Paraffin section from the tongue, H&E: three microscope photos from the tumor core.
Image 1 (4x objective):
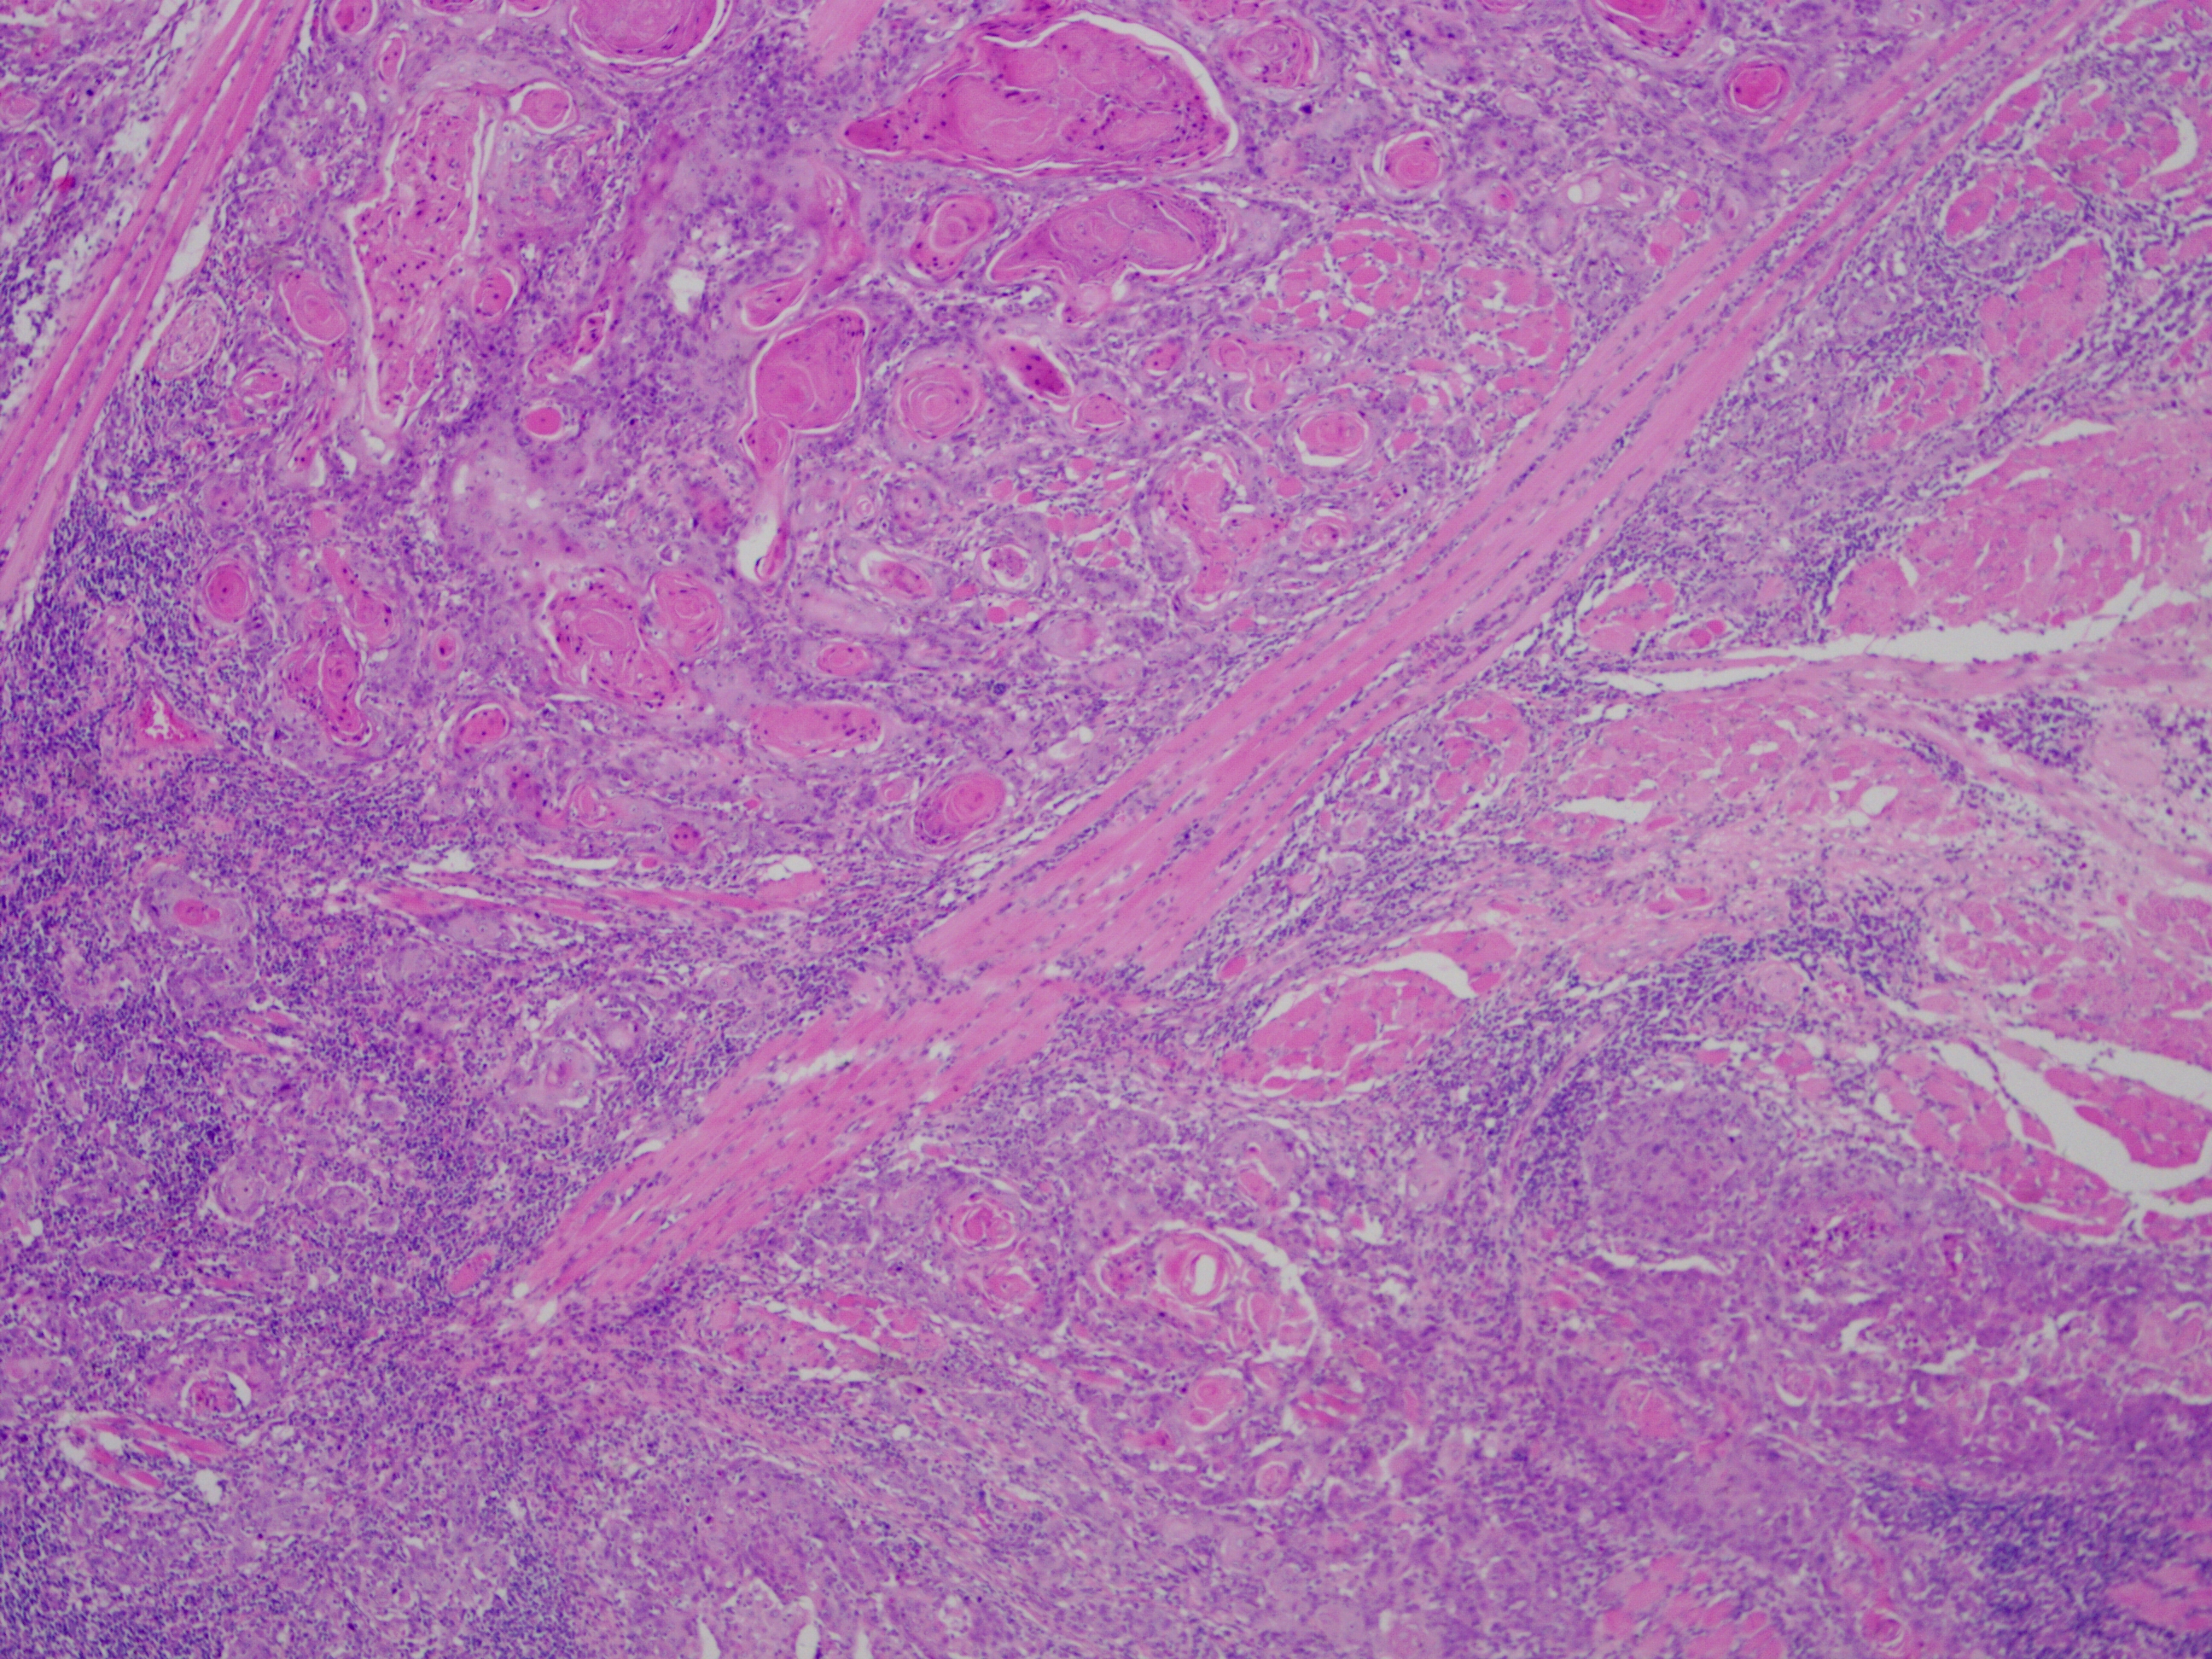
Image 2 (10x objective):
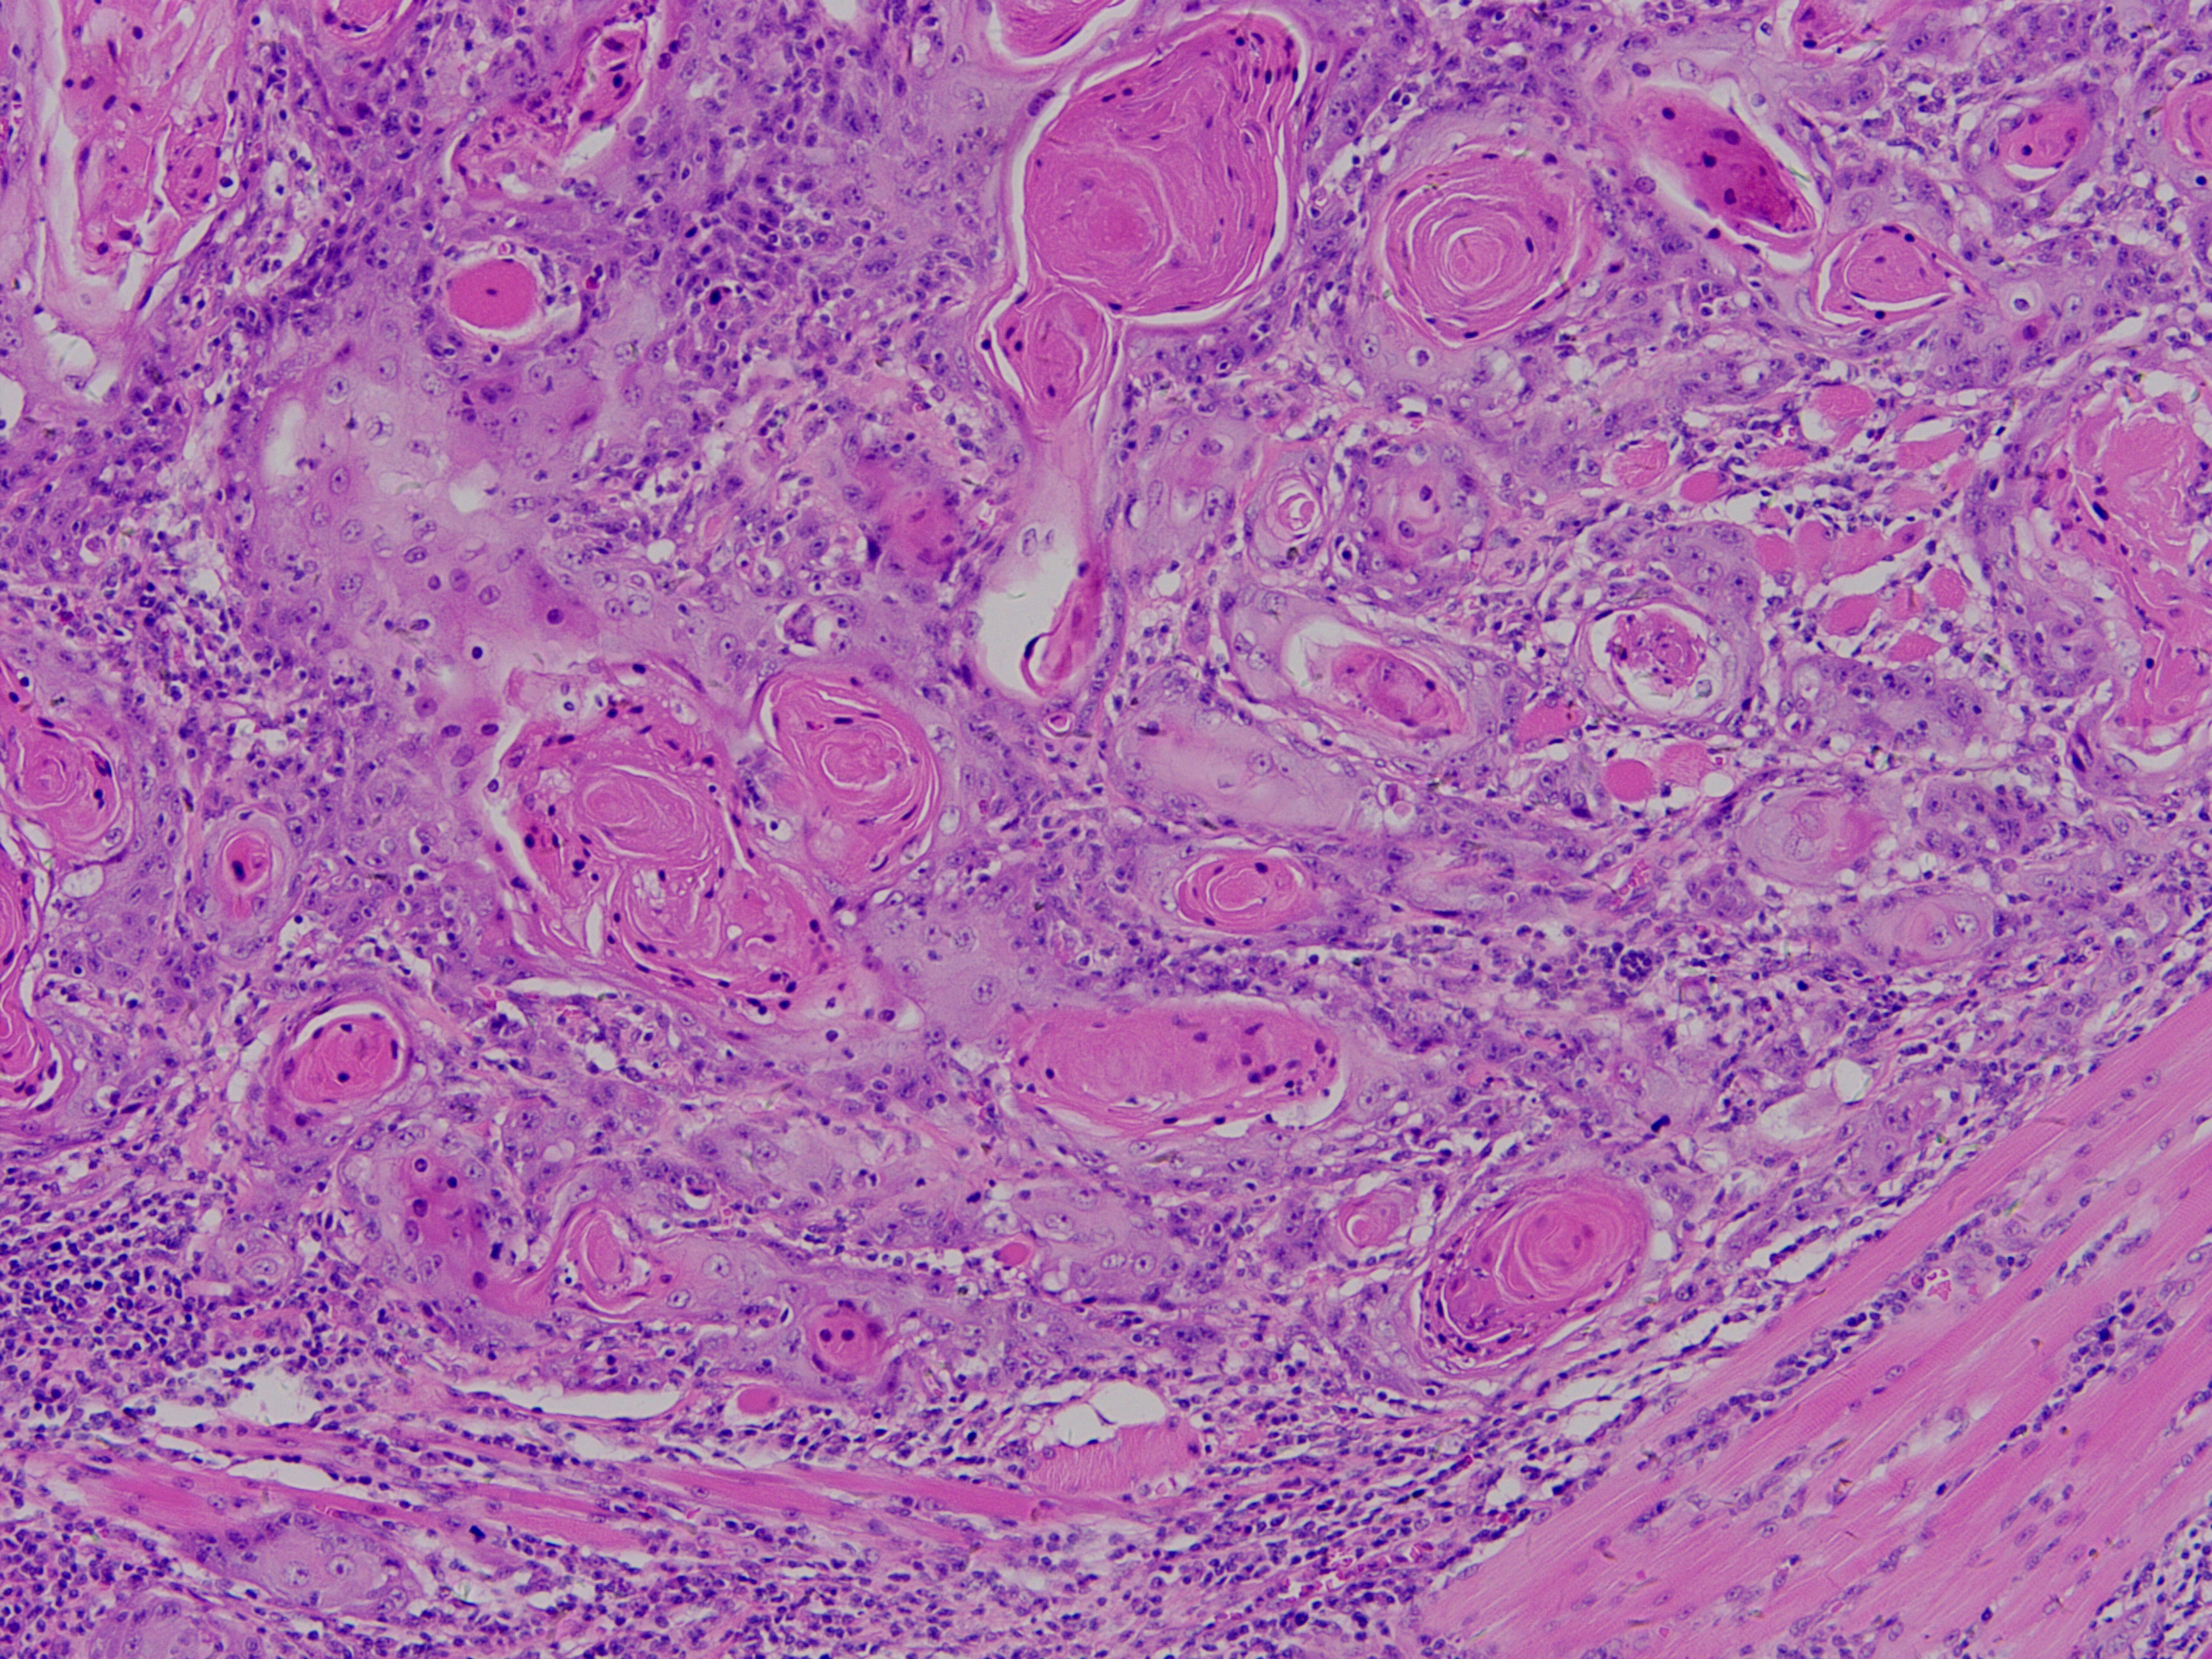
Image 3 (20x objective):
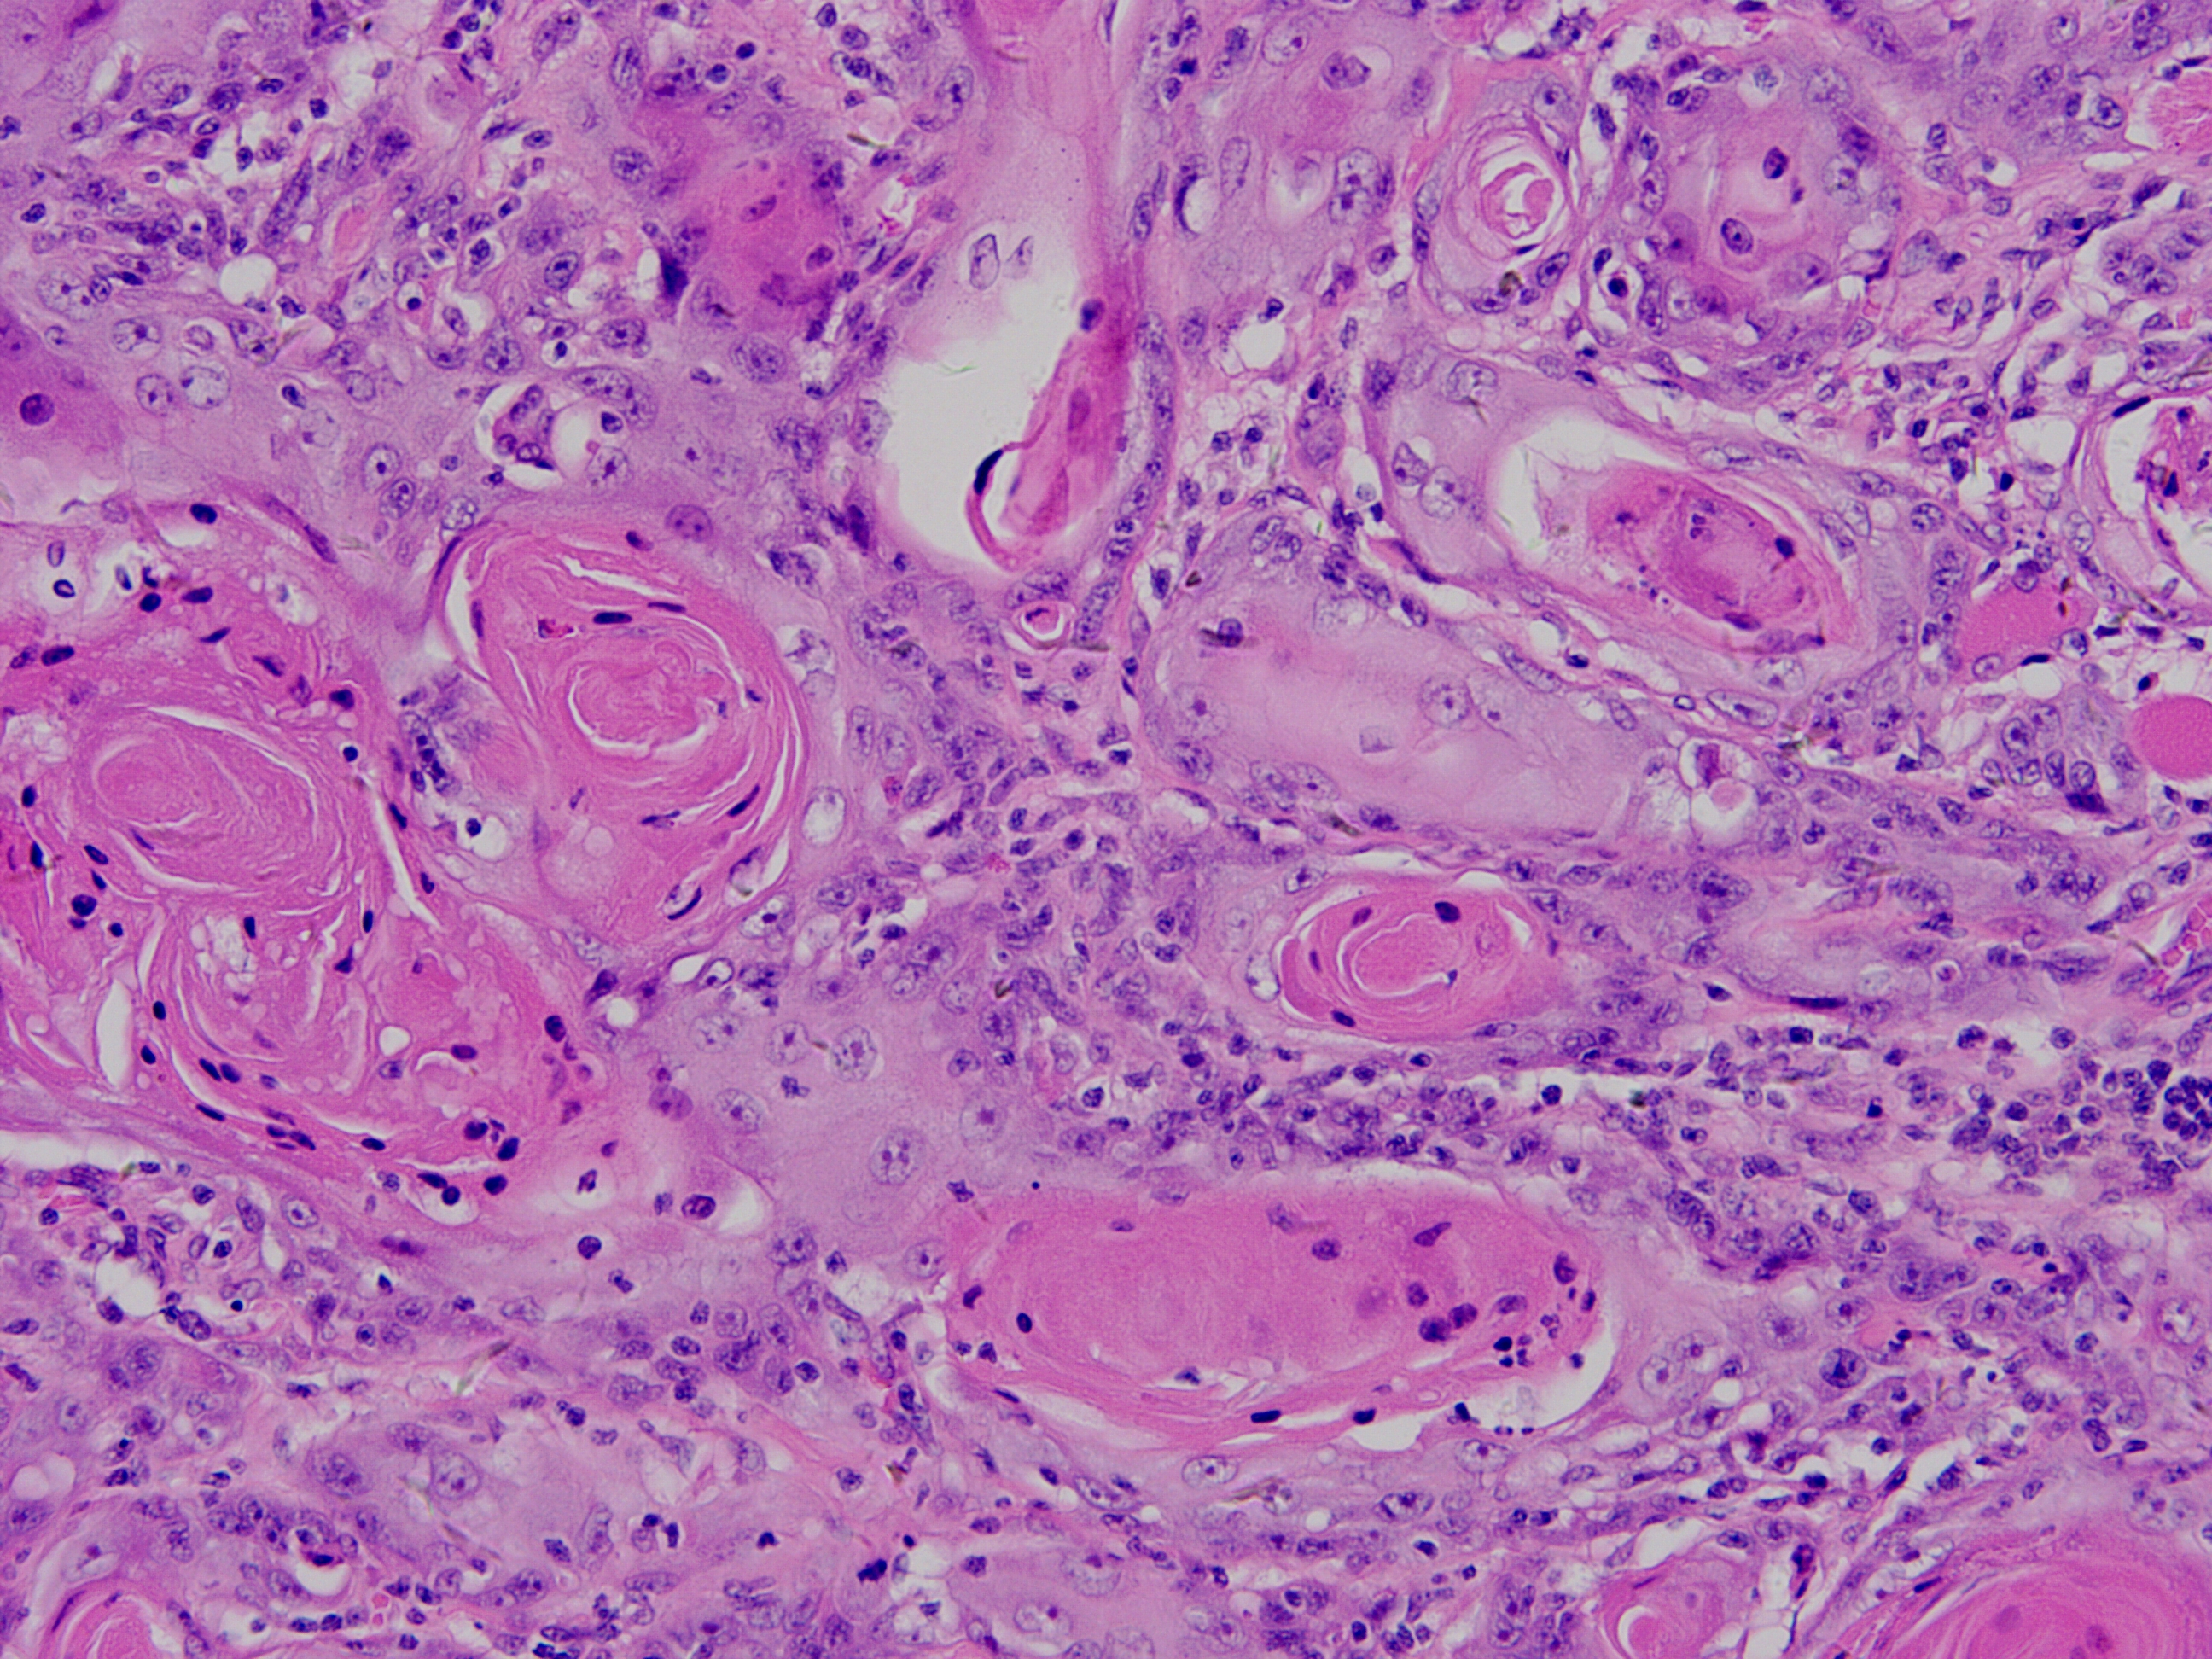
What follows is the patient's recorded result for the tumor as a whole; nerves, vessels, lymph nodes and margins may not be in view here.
The recorded diagnosis is well differentiated squamous cell carcinoma (G1). Recorded findings include perineural invasion, vascular invasion and lymph node metastasis. The record gives the resection margin as clear of tumor.